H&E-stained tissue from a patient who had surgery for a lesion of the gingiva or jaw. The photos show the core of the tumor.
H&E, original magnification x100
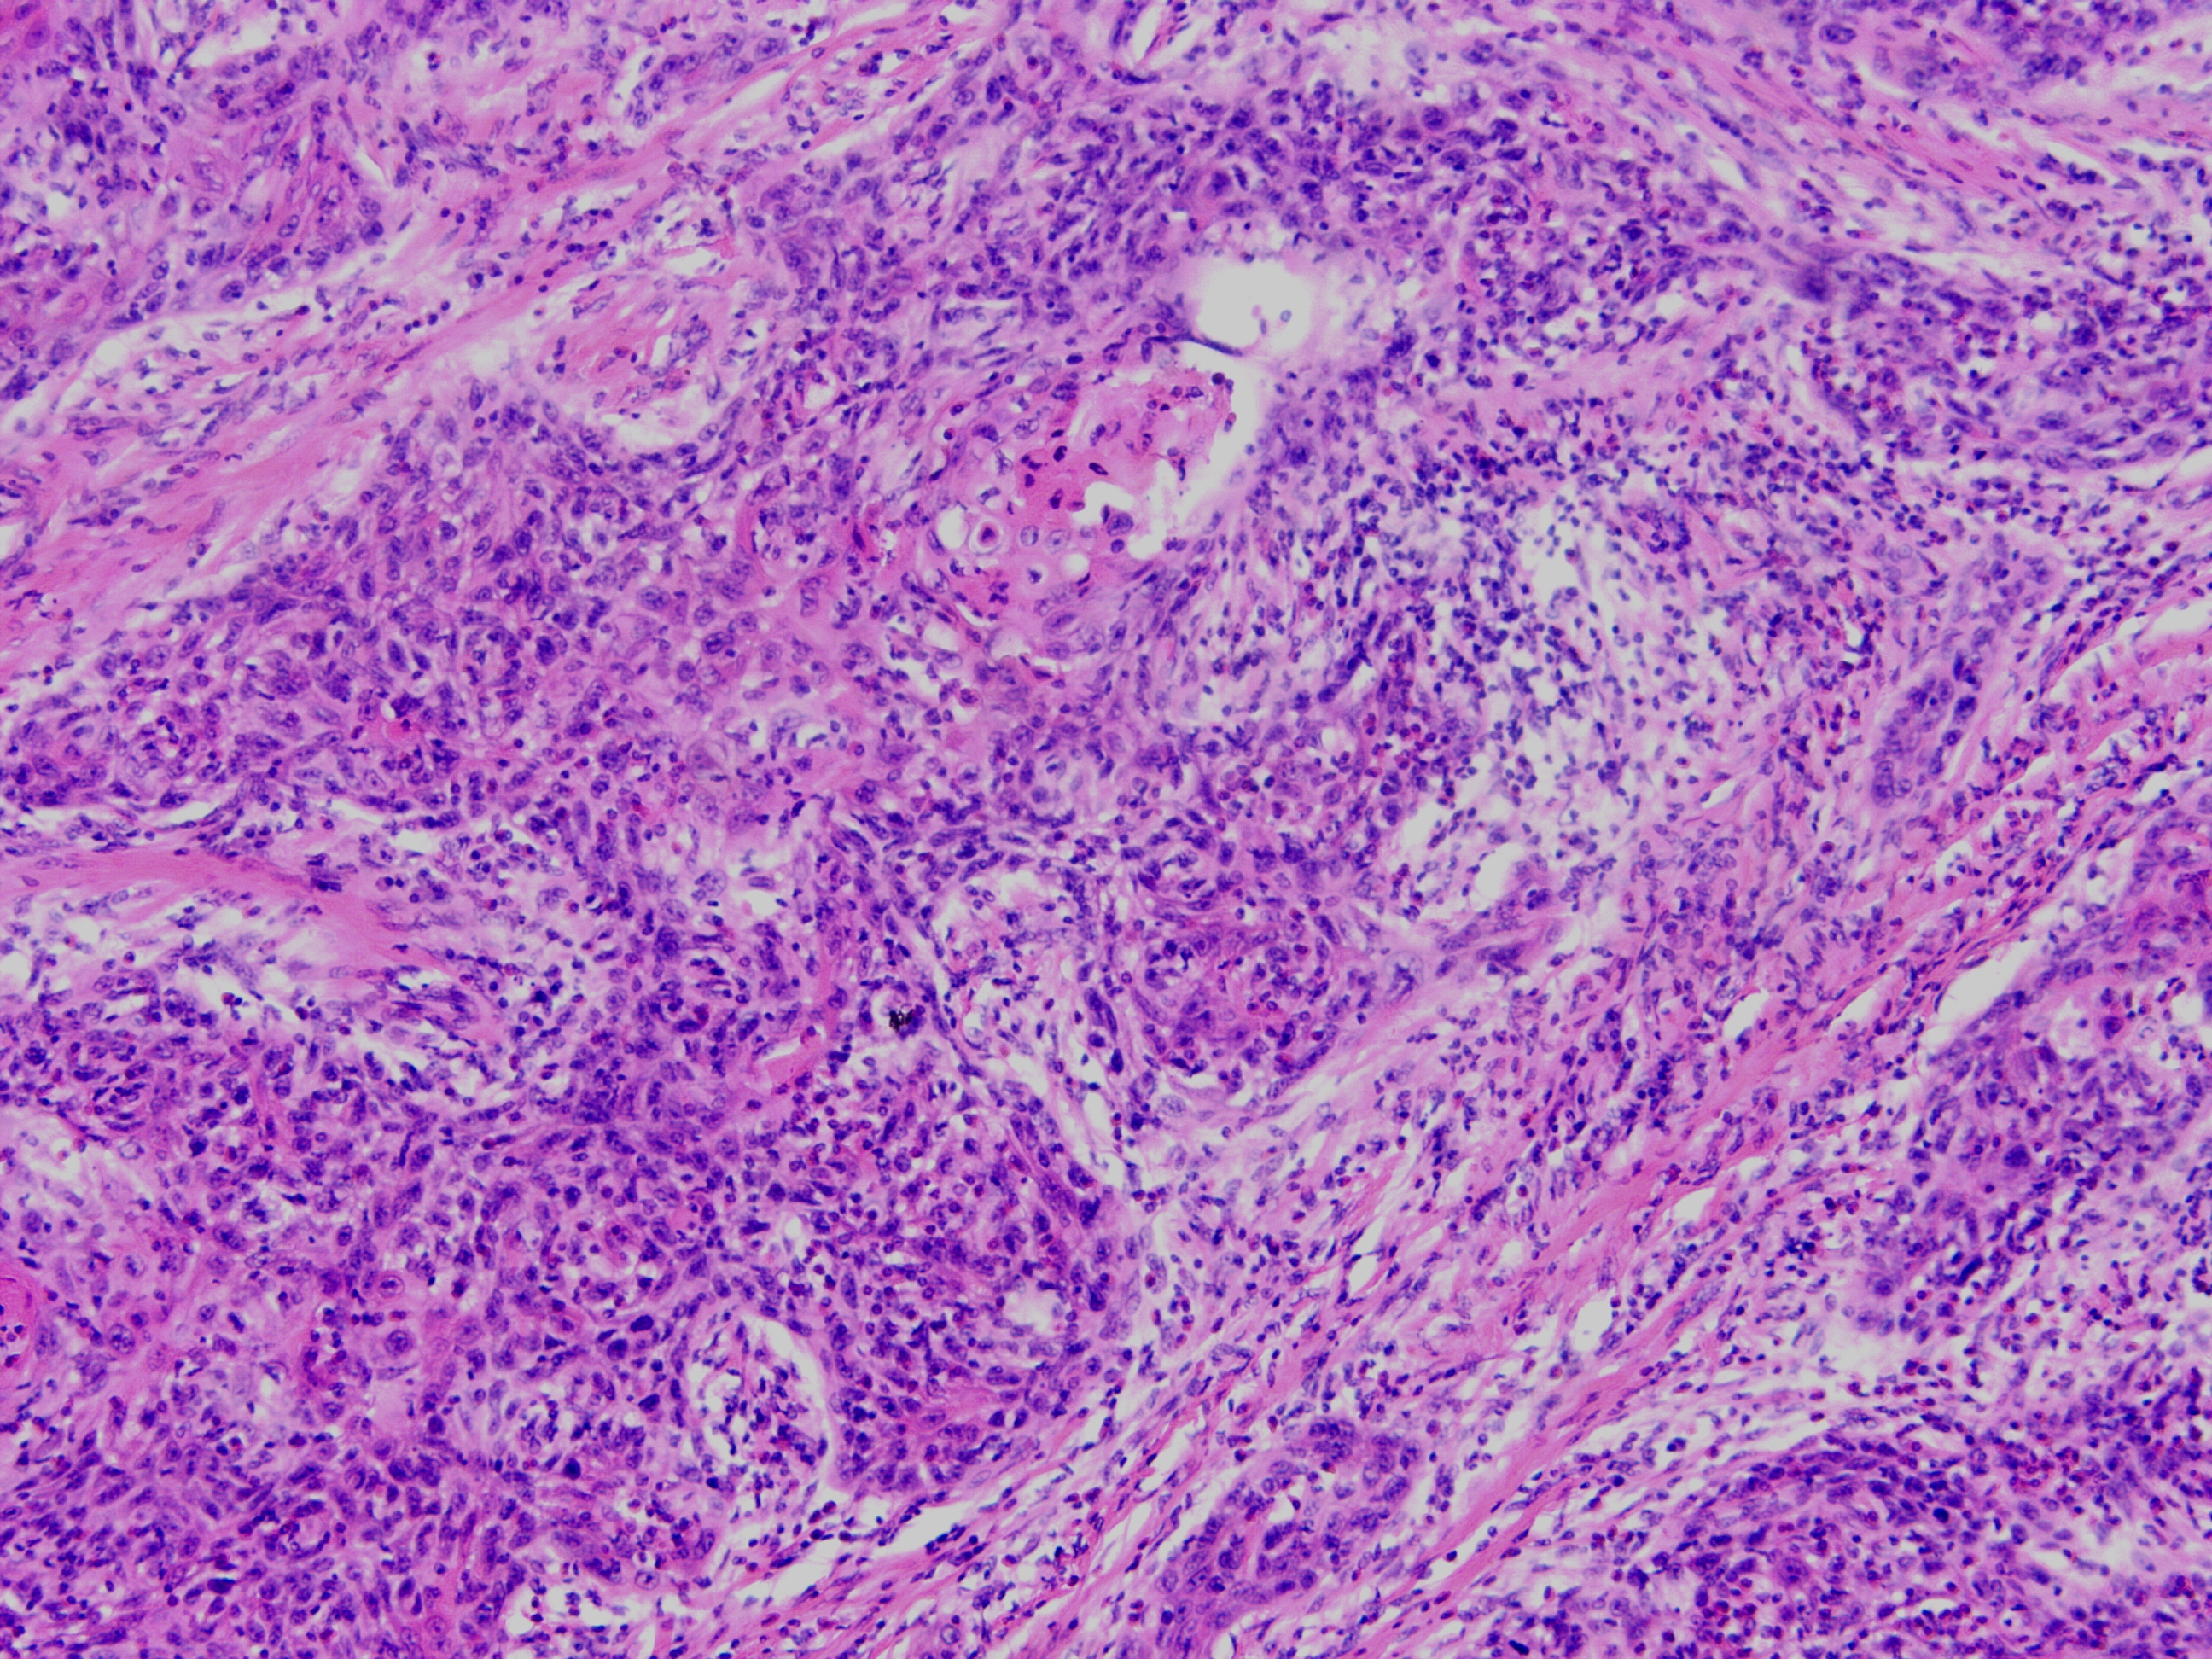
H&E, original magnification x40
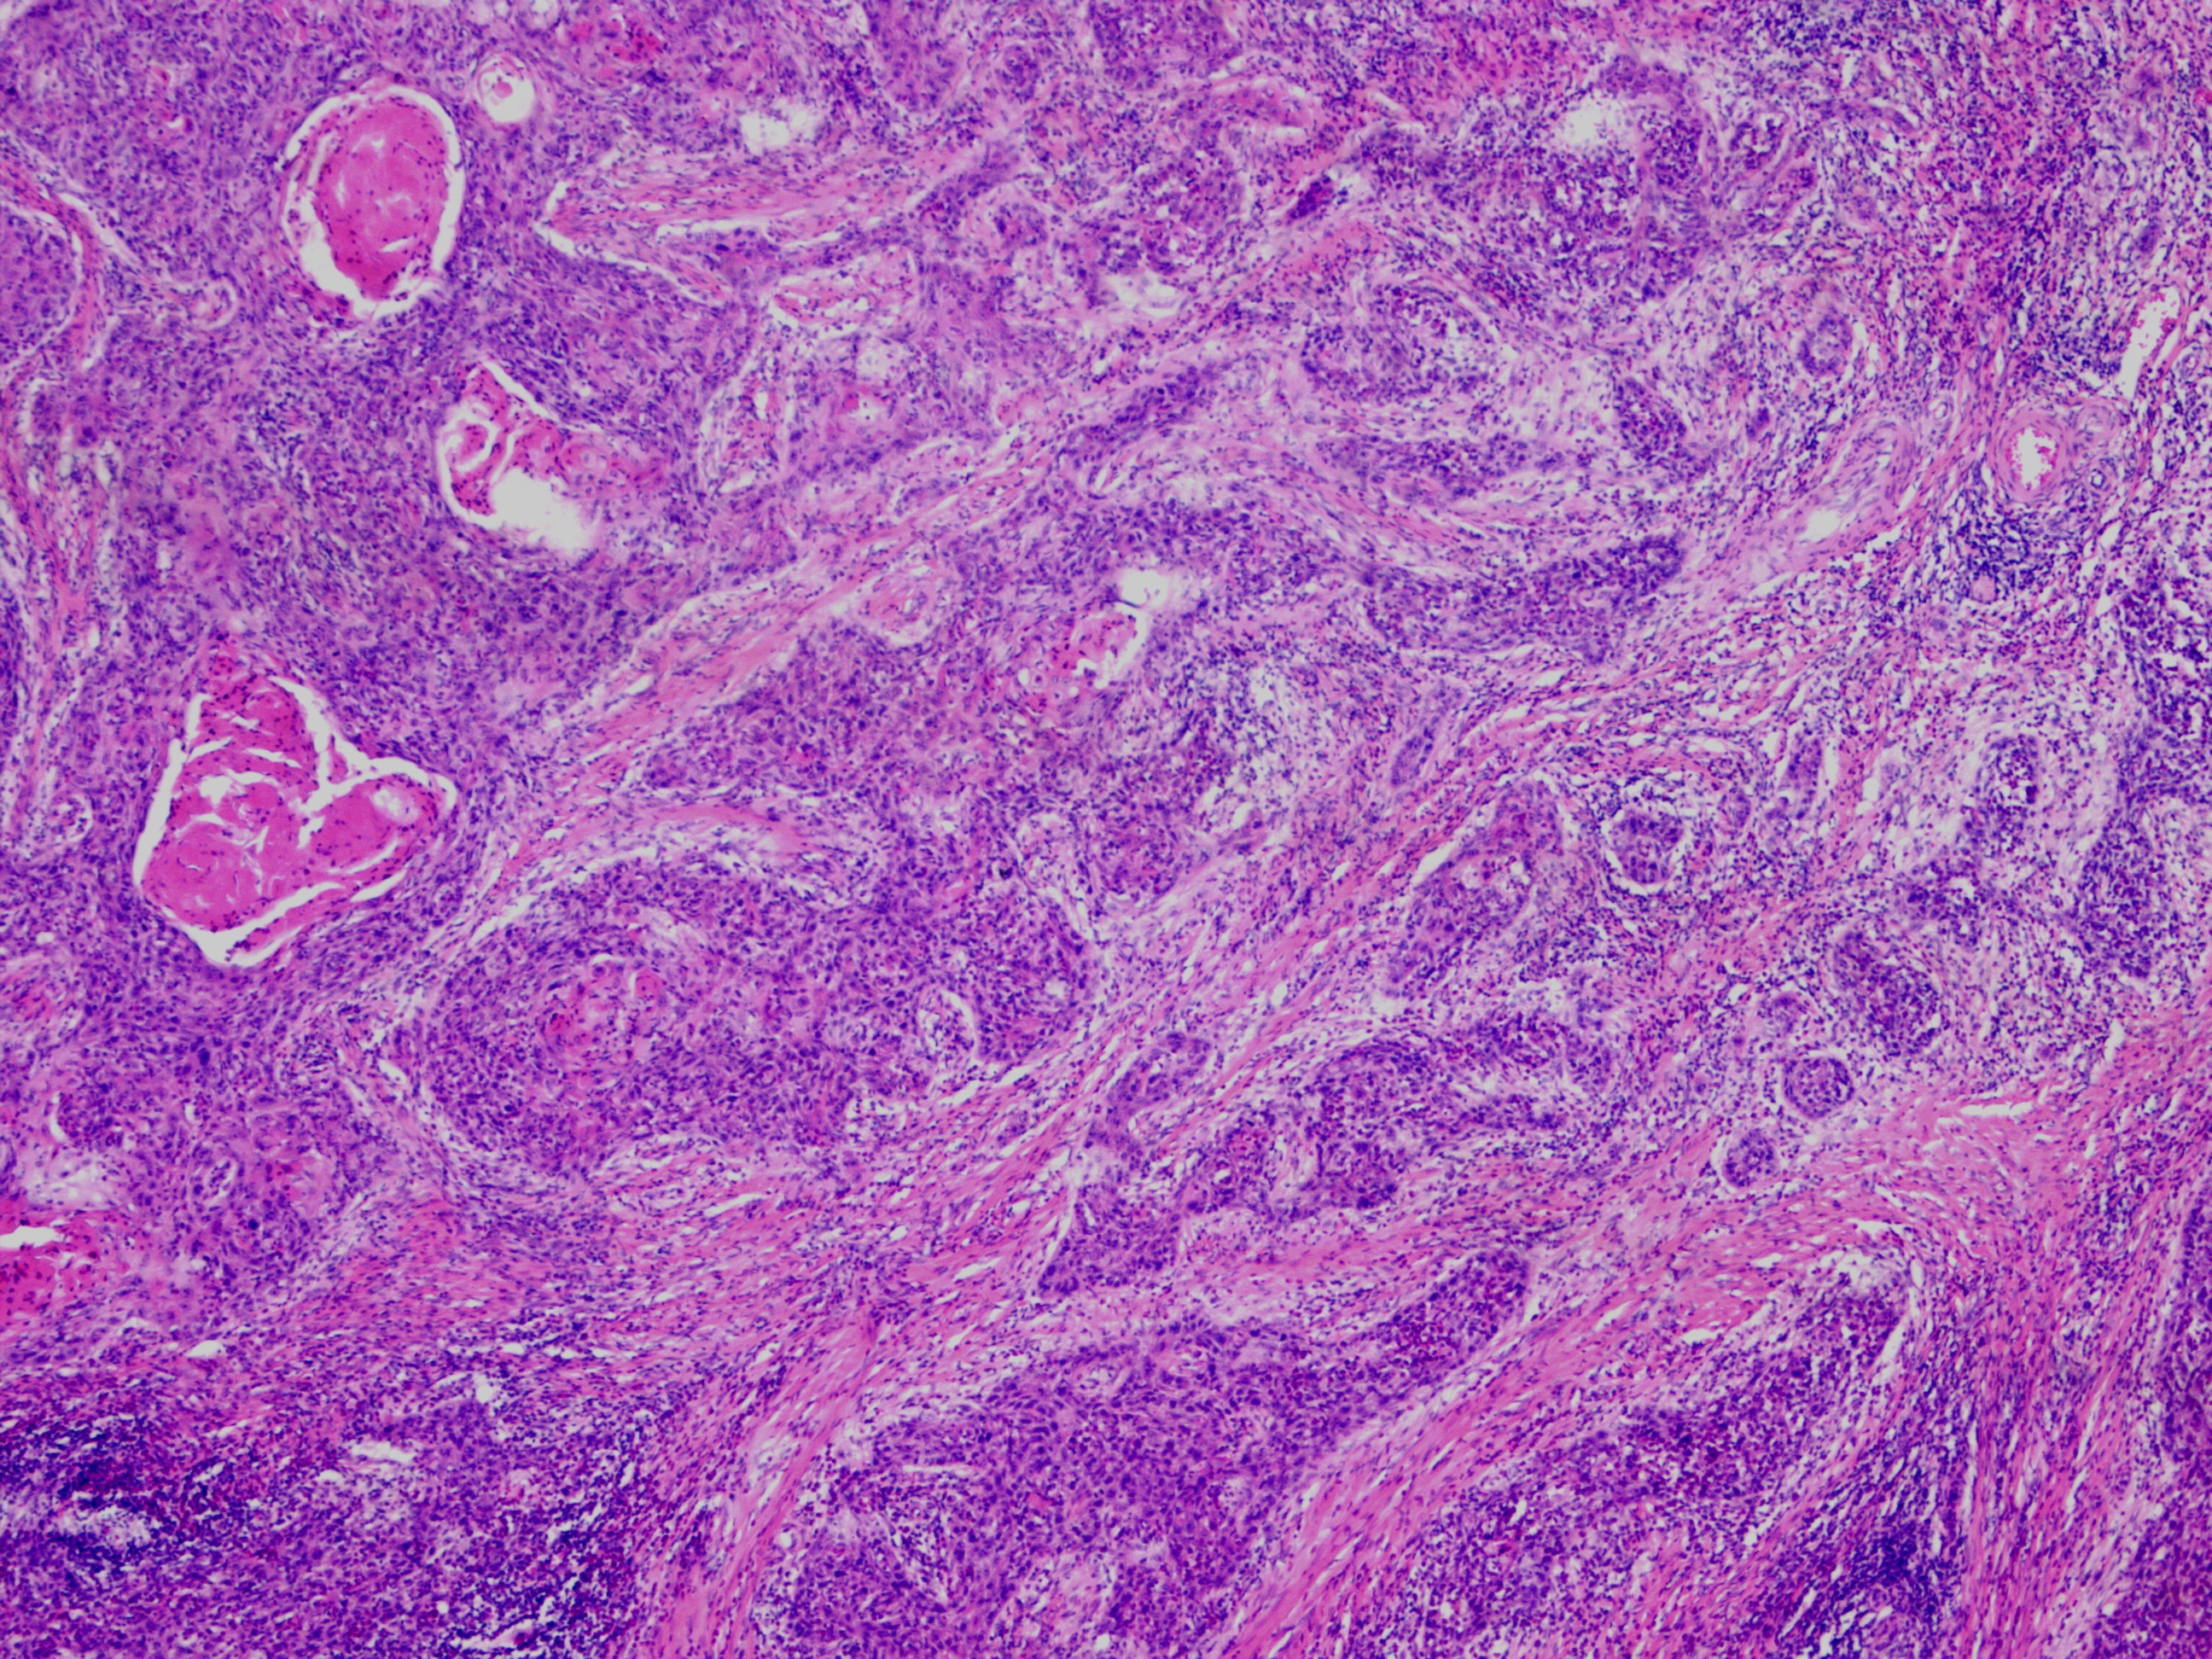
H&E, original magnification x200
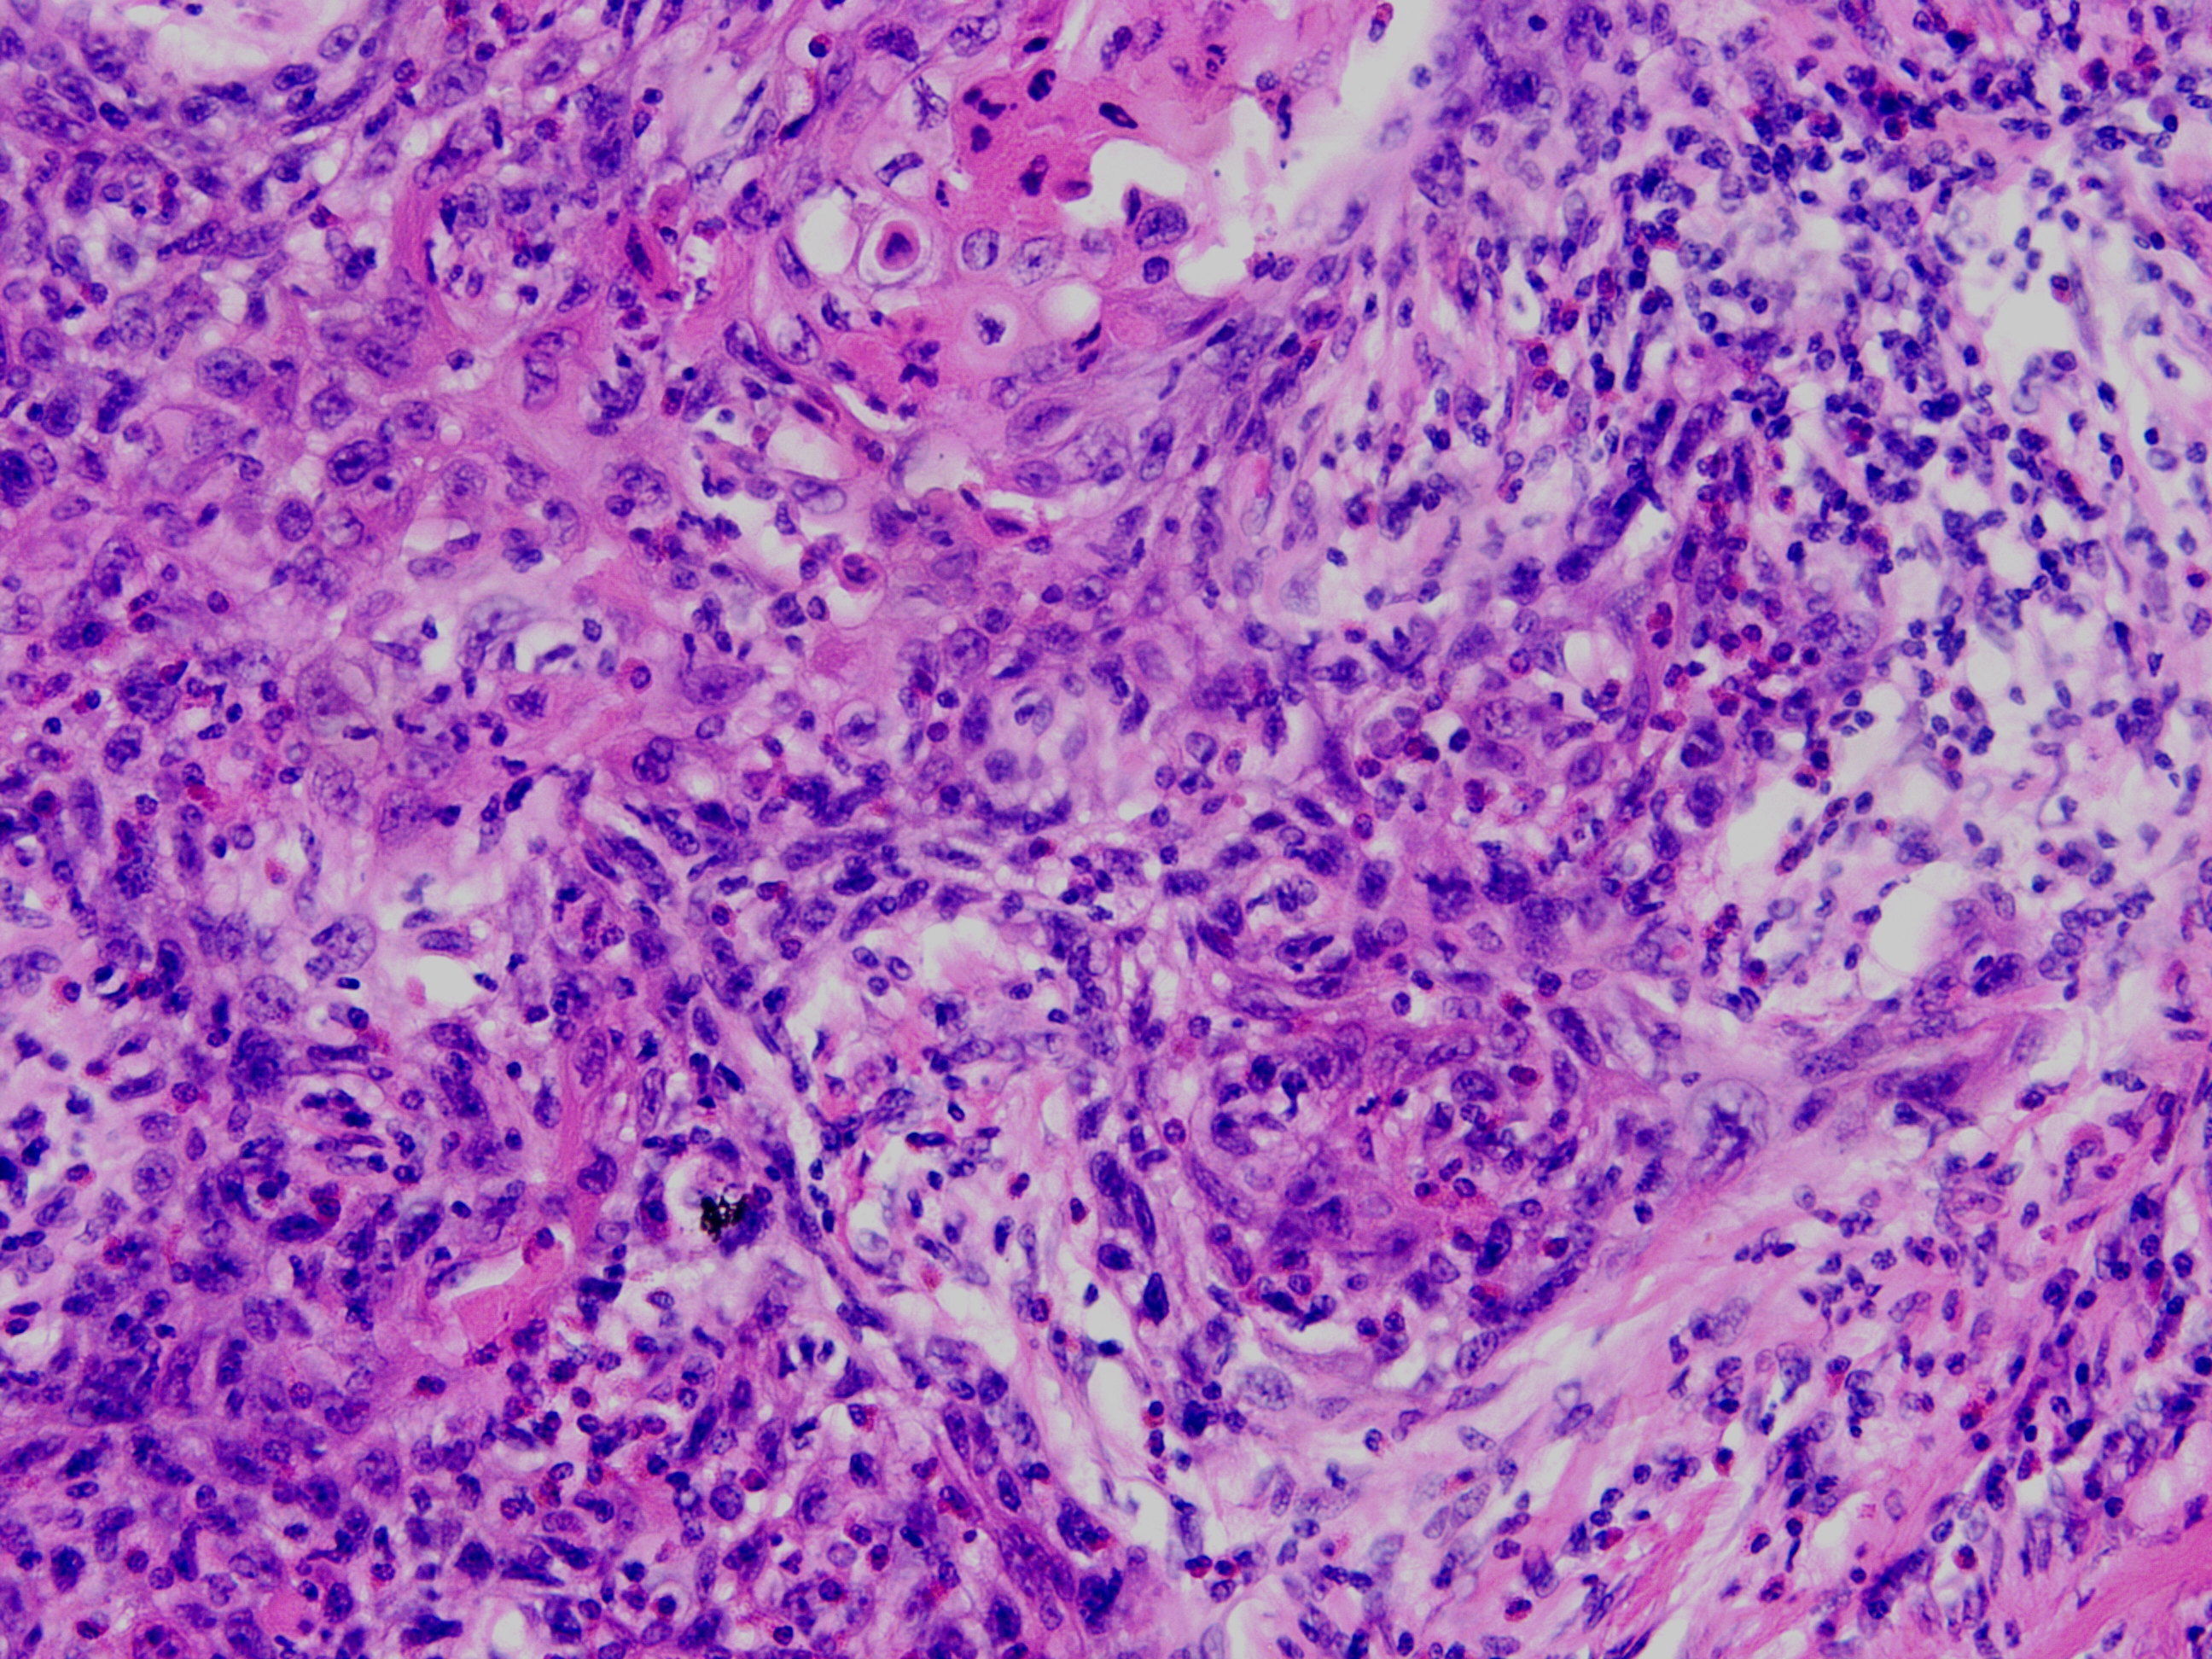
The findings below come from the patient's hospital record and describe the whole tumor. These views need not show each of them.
The recorded diagnosis is moderately differentiated oral squamous cell carcinoma. The record does not list vascular invasion, perineural invasion (PNI) or regional lymph node metastasis. The record gives the resection margin as negative.